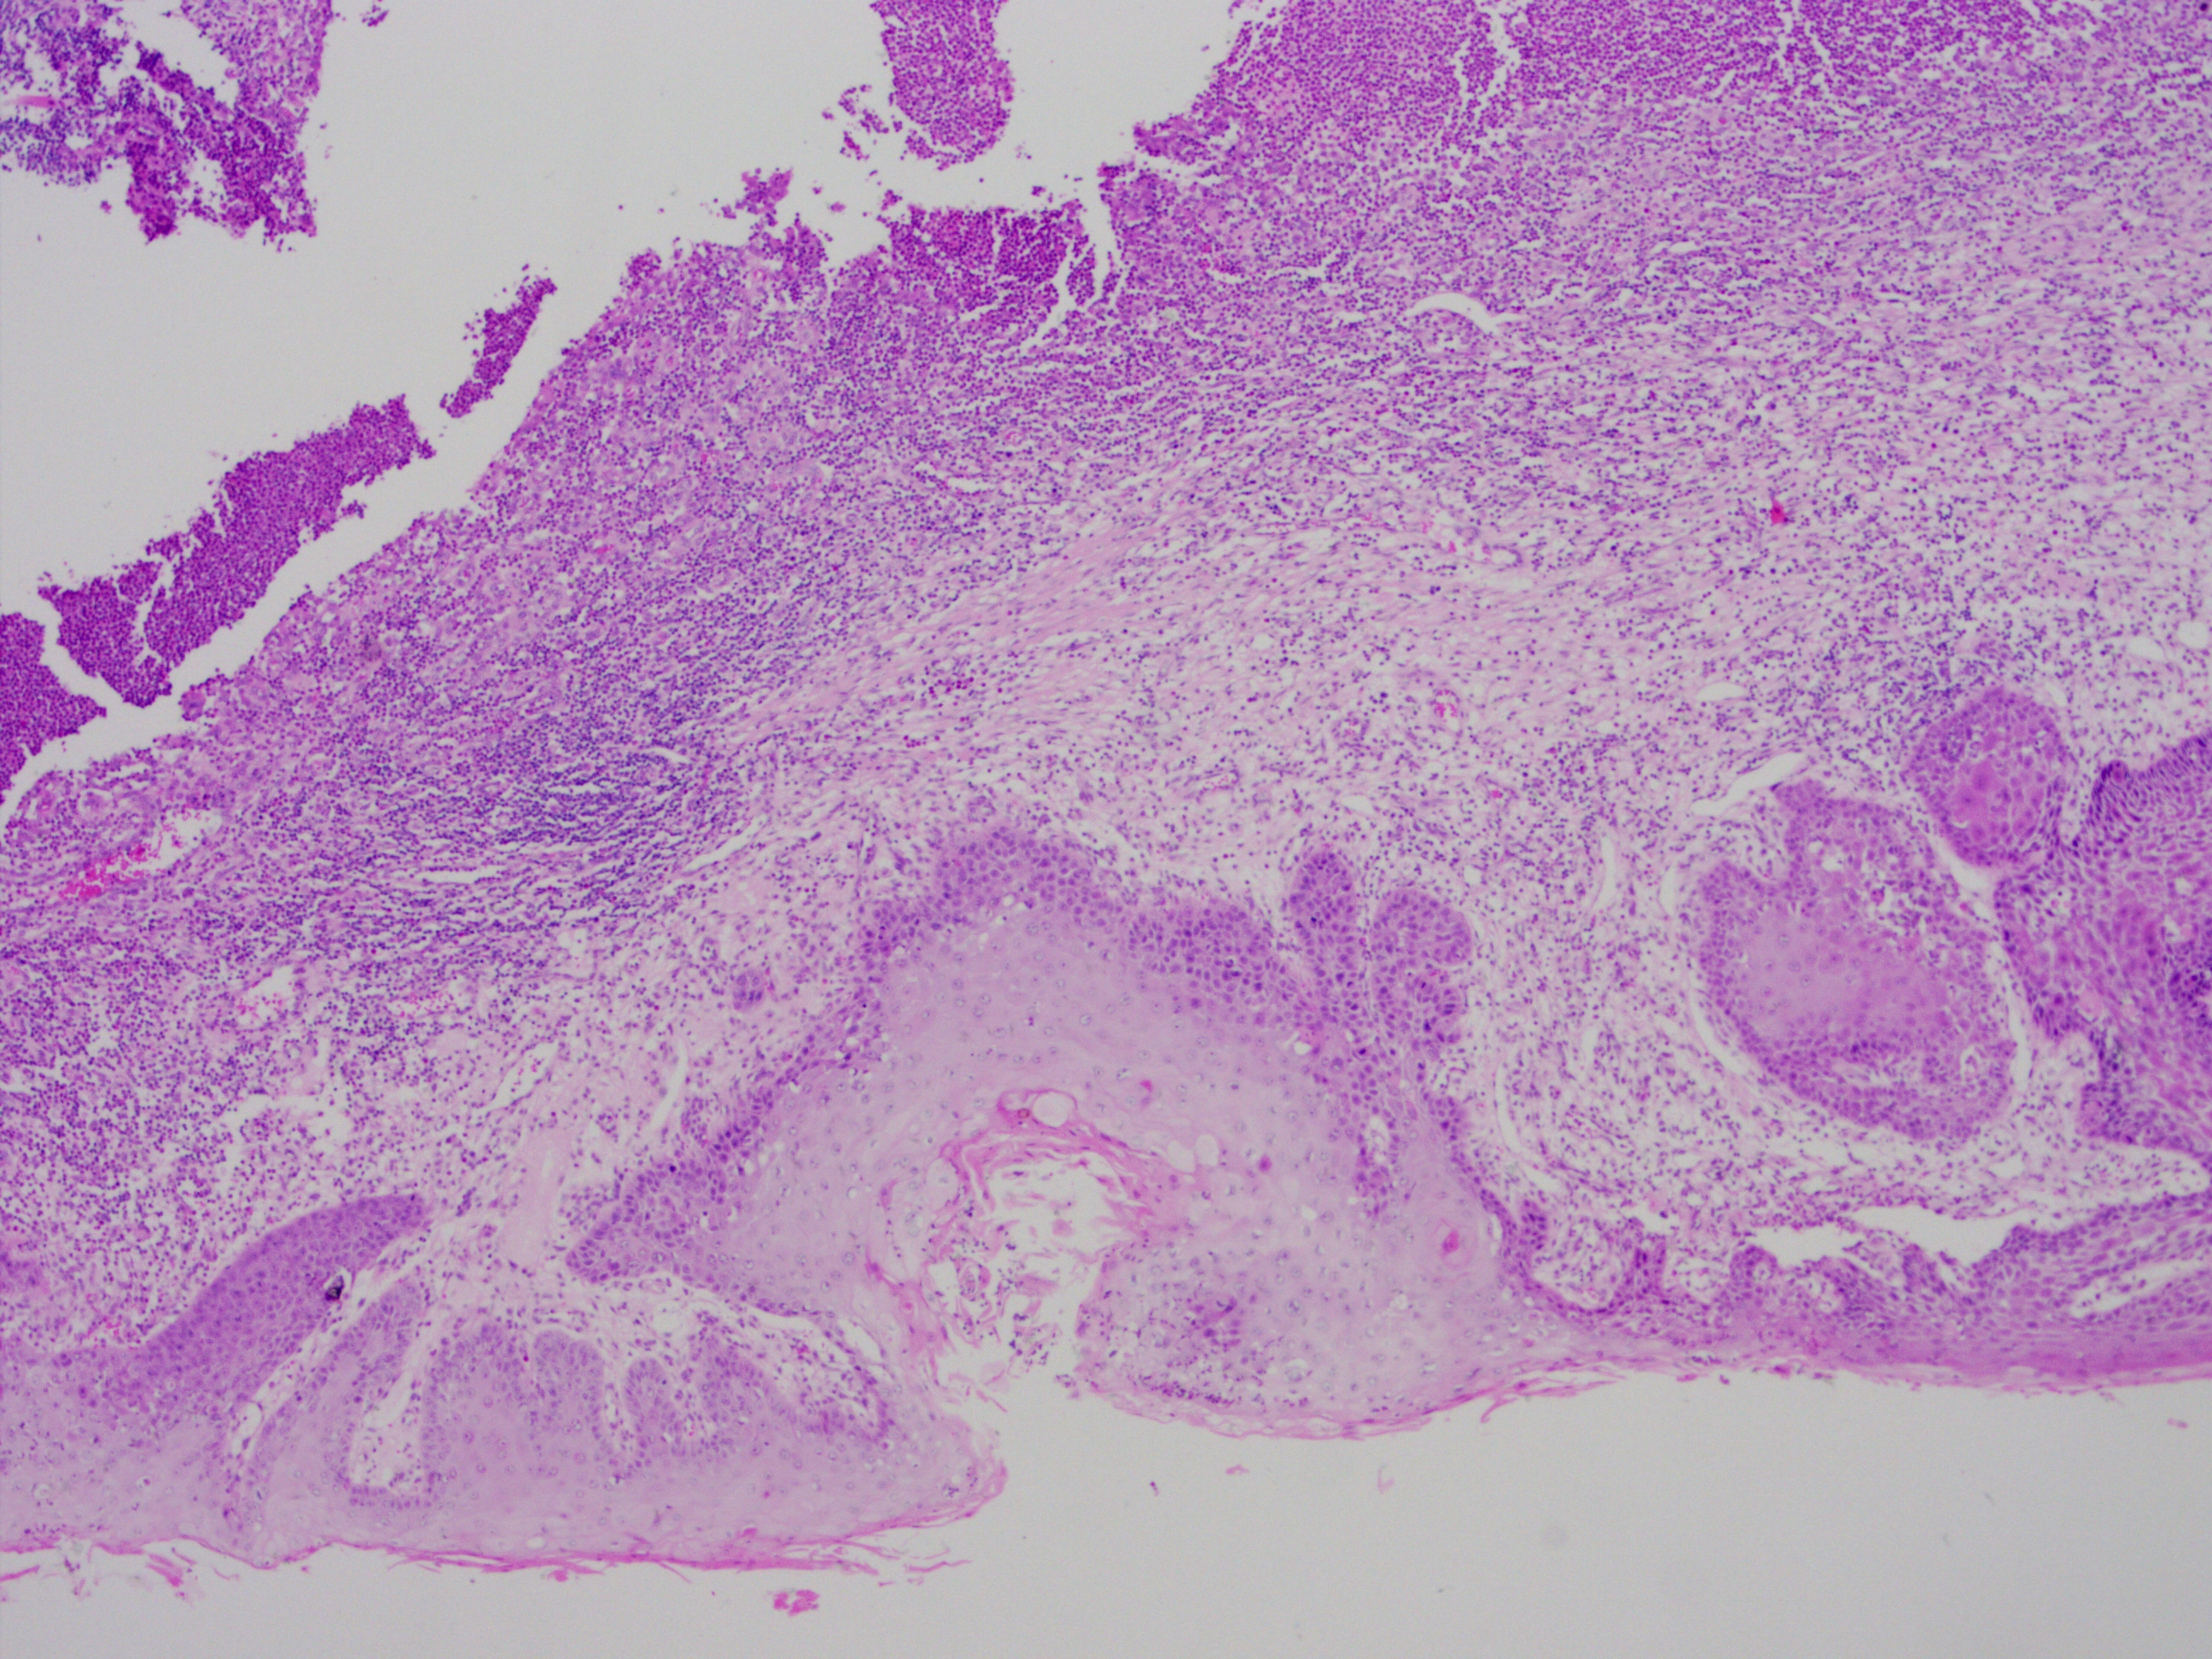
Figure 1. H&E, 4× objective.
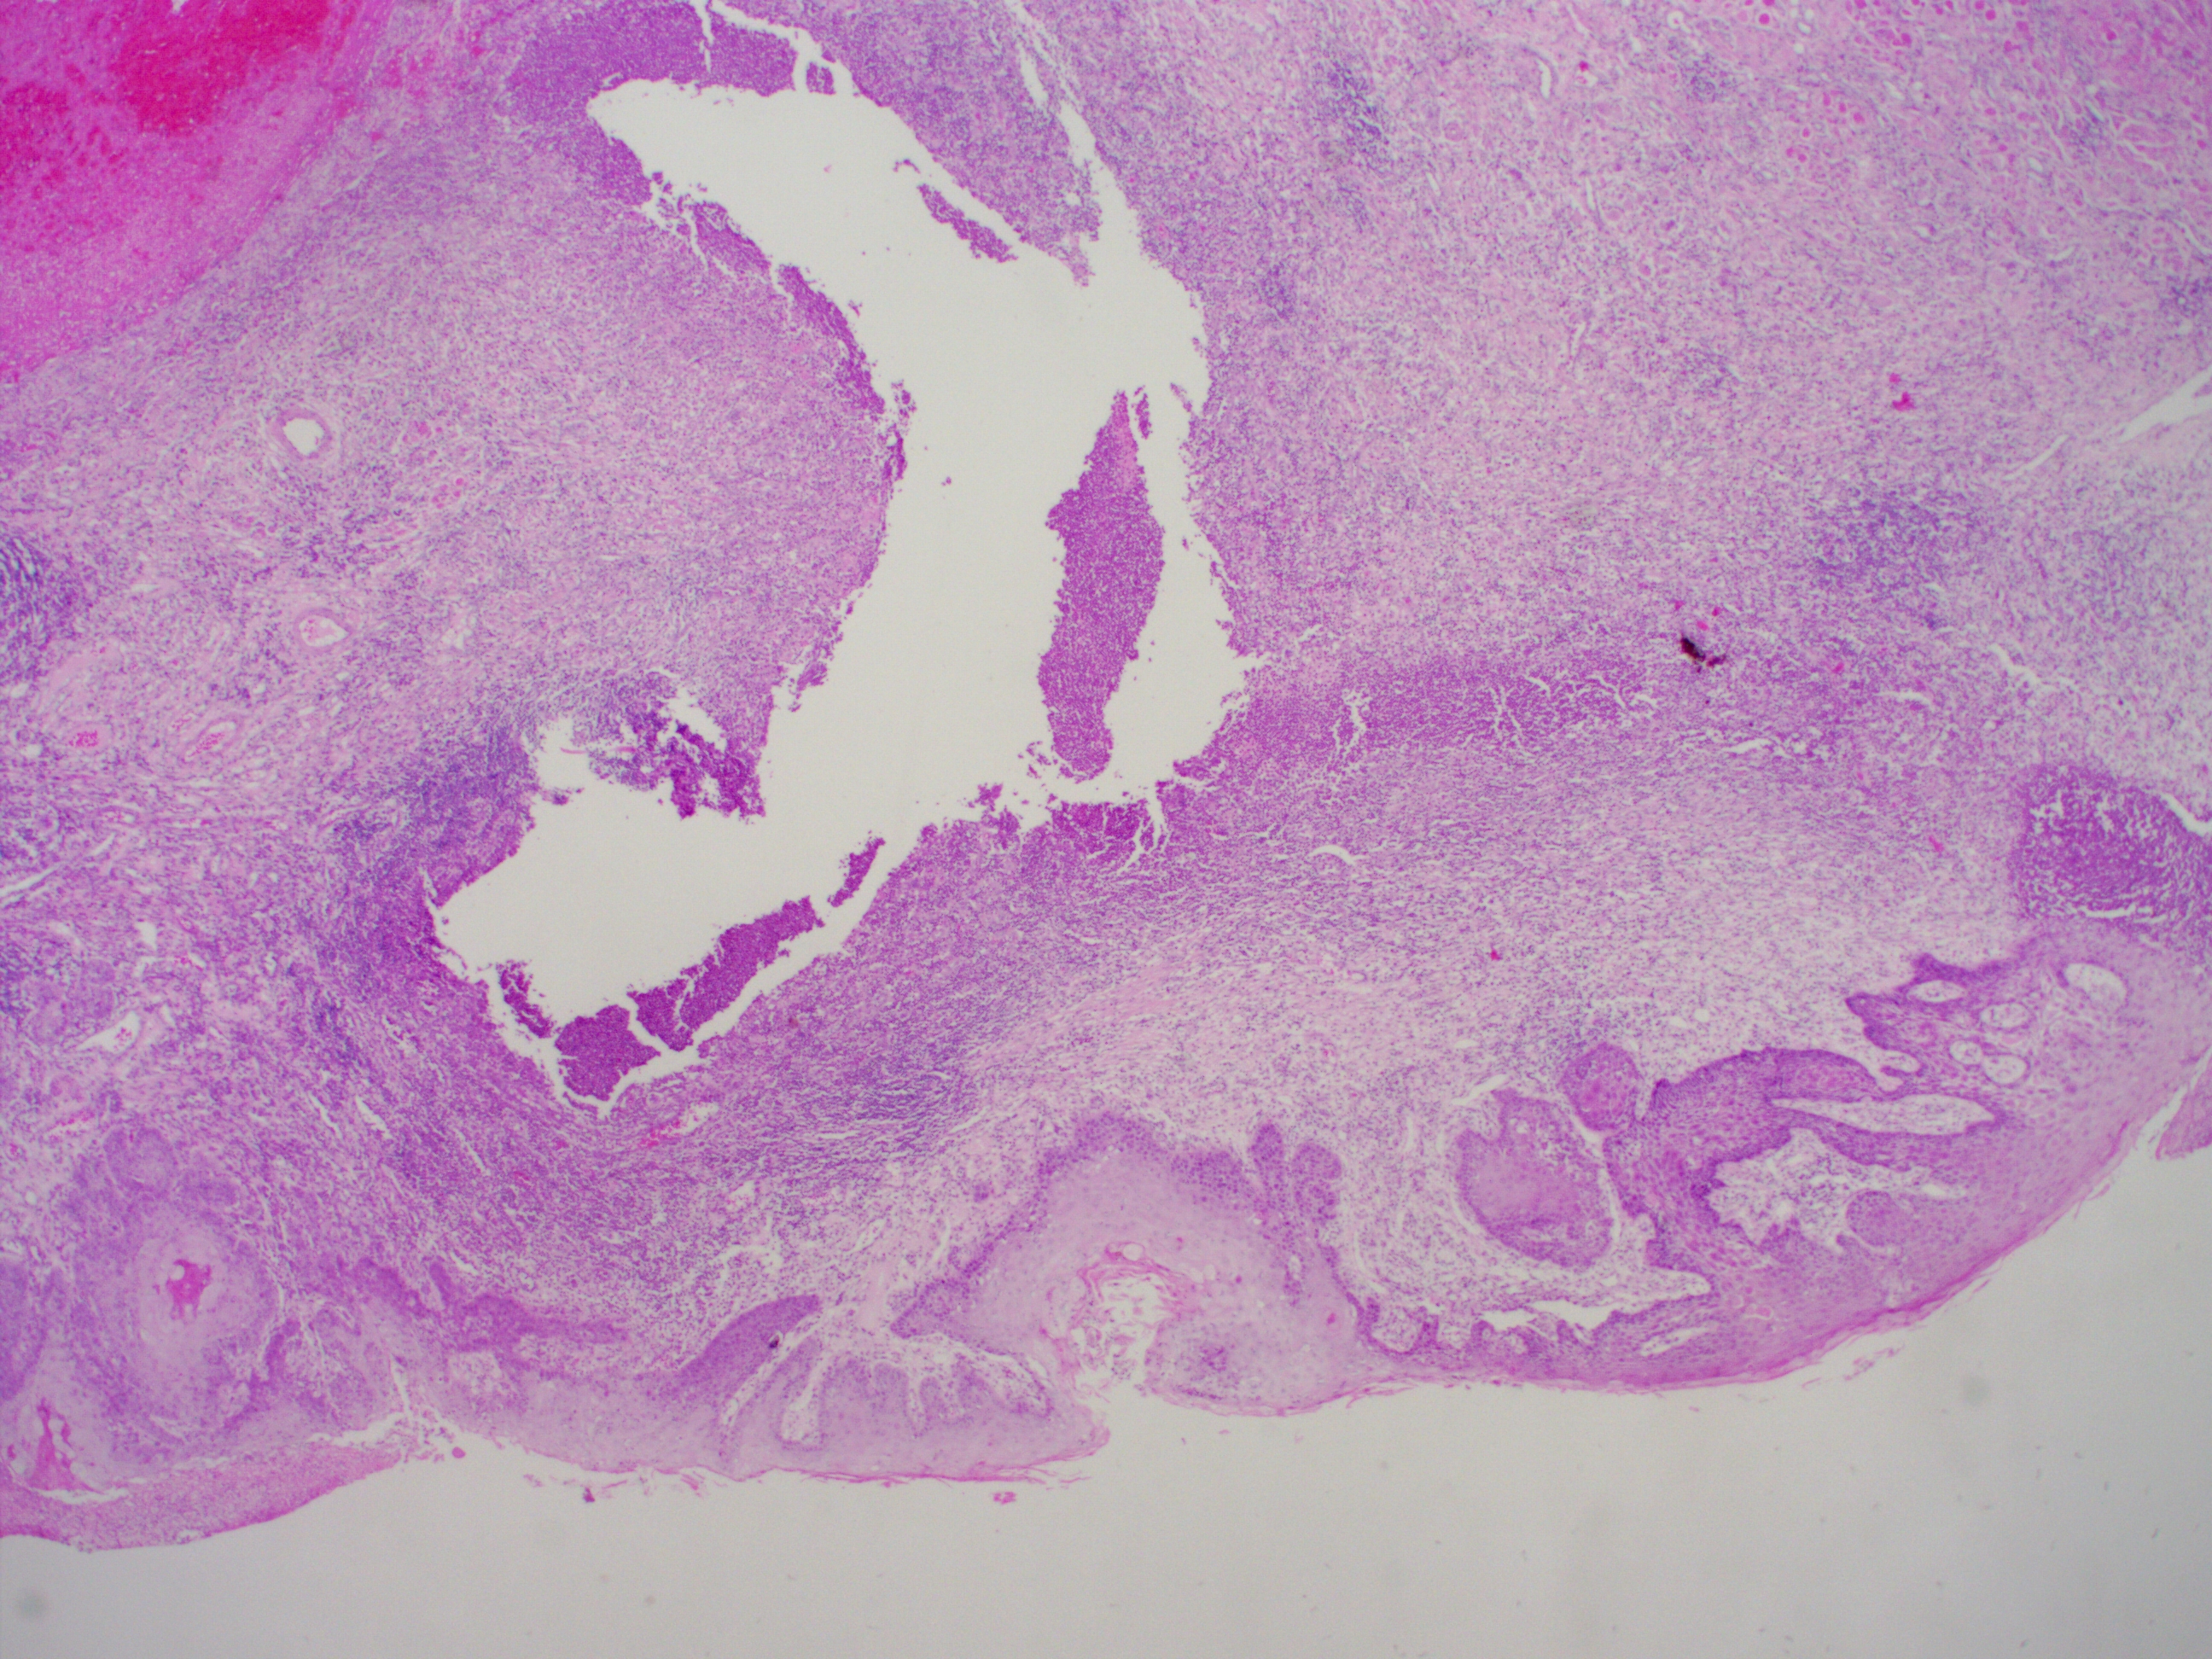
Figure 2. H&E, 2× objective.
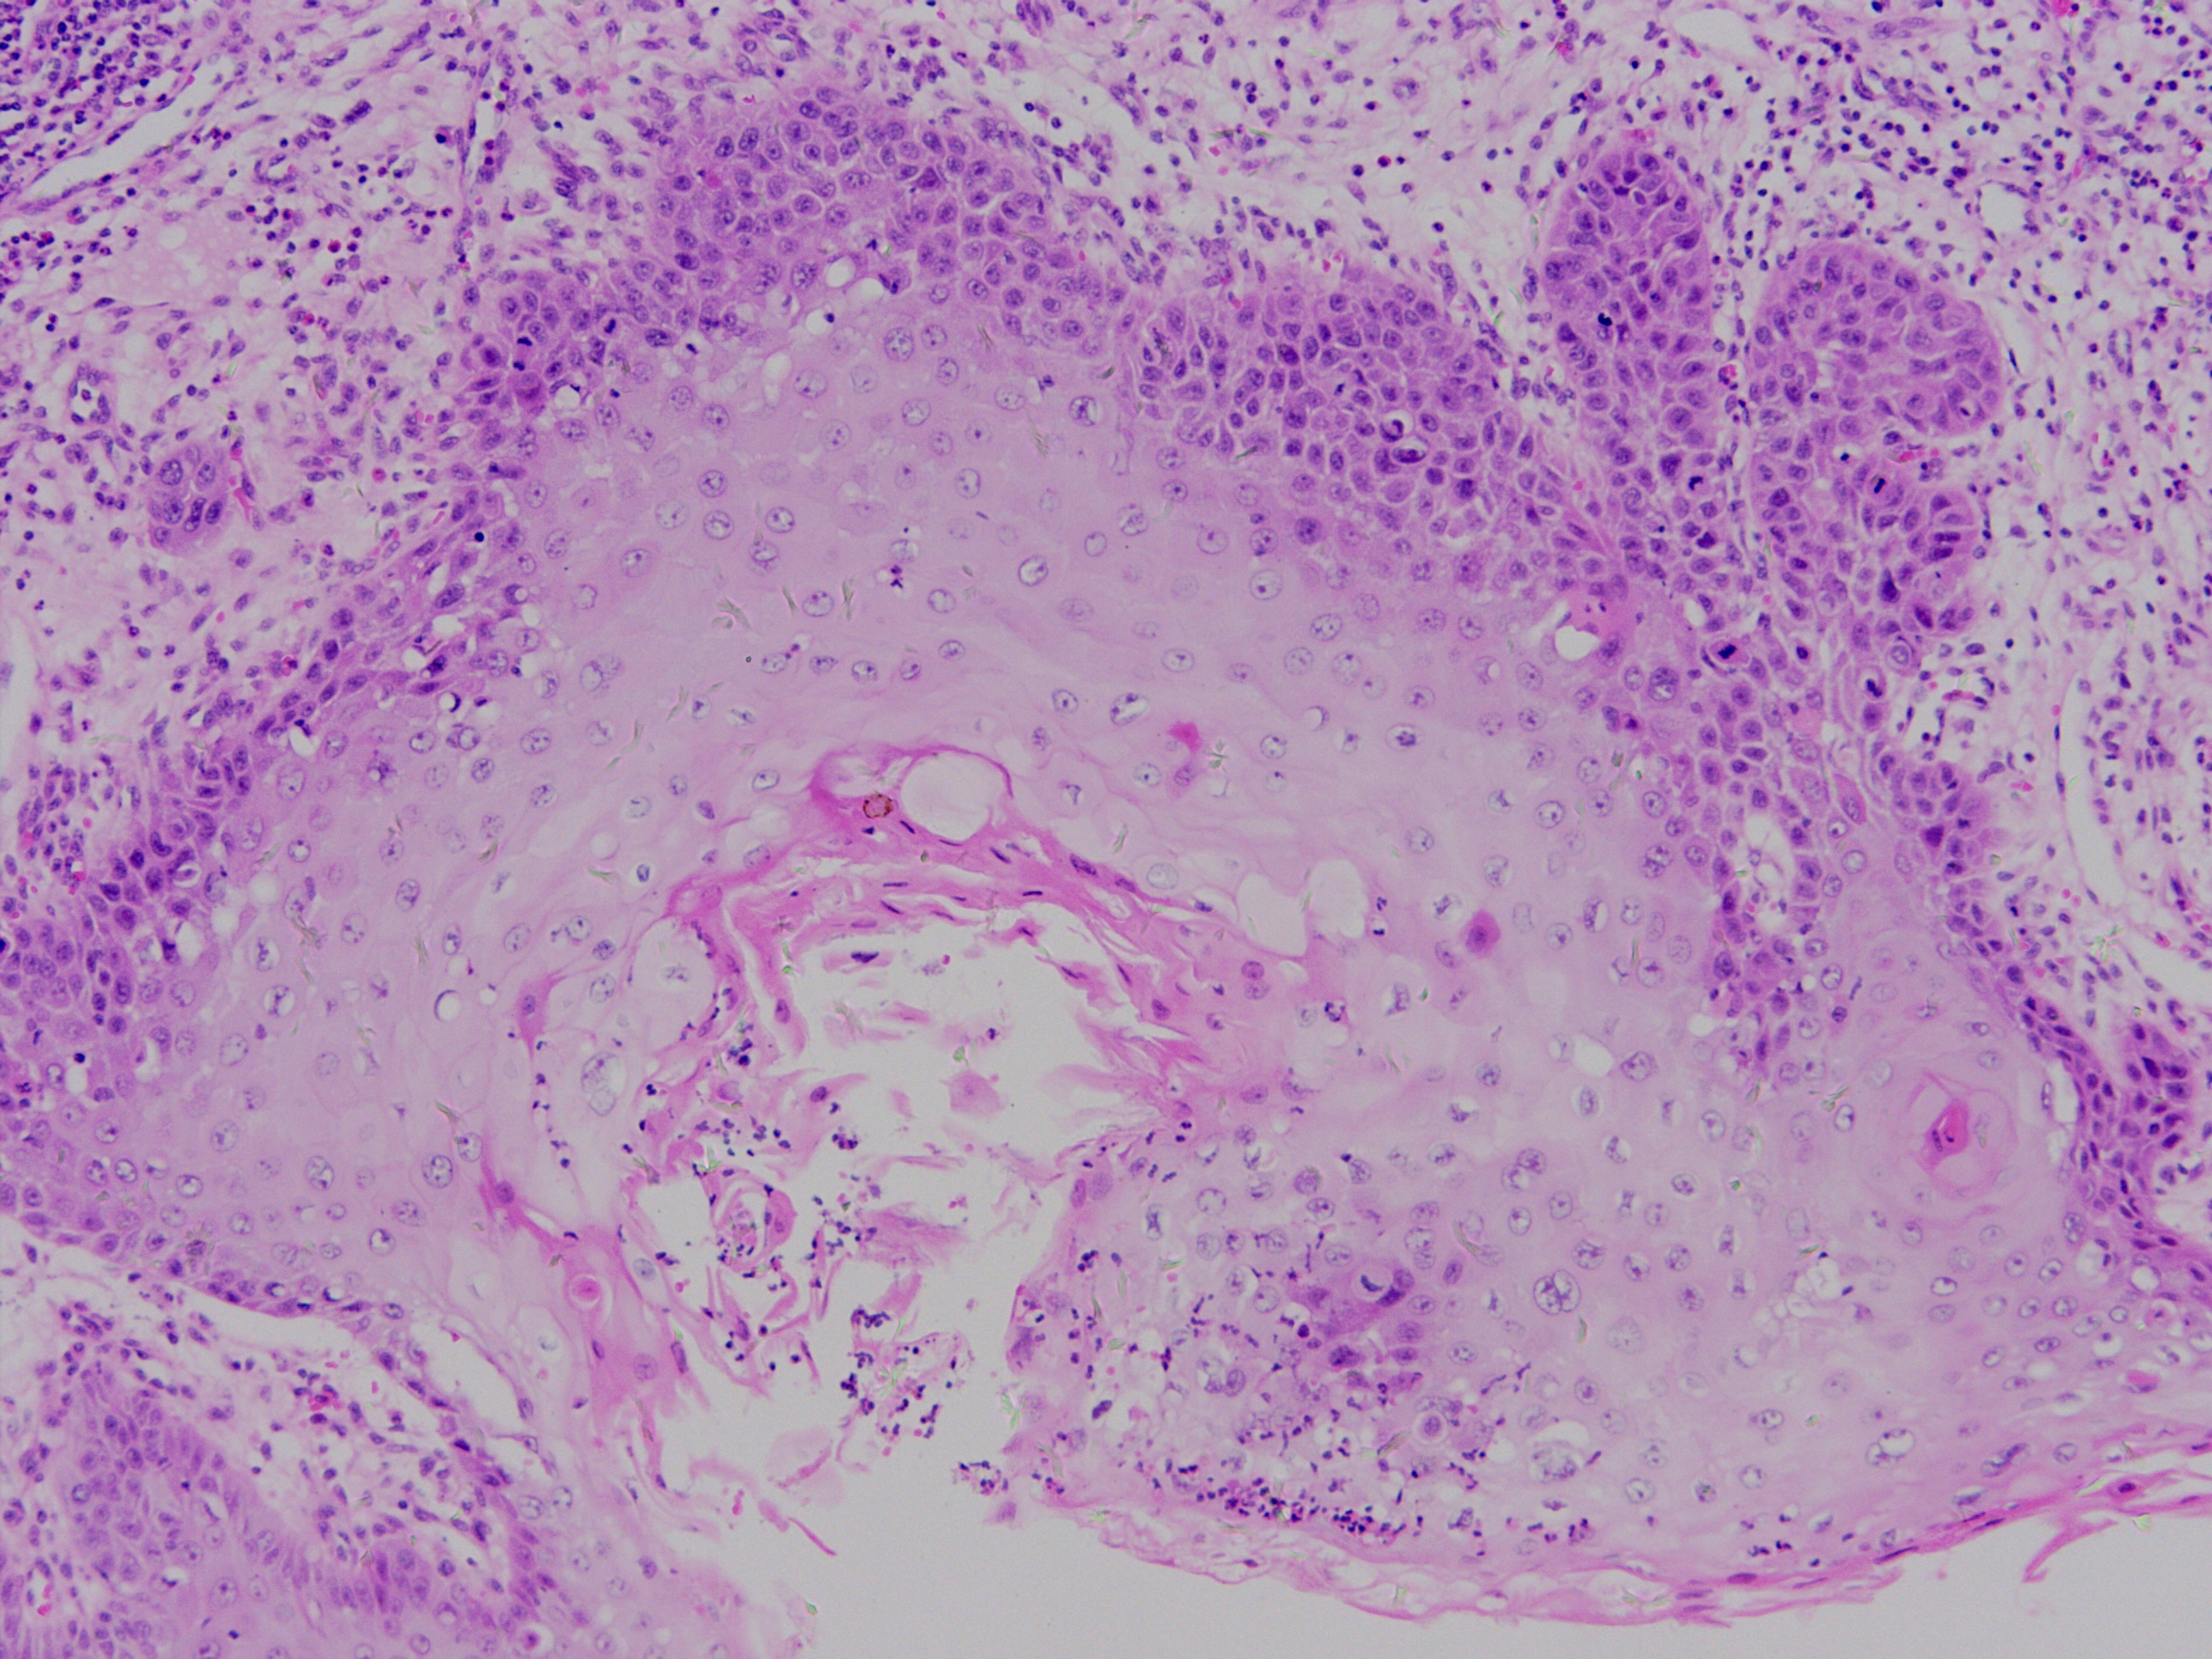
Figure 3. H&E, 10× objective.
Light microscopy, hematoxylin and eosin stain, tissue from the tongue. In view is the lesion.
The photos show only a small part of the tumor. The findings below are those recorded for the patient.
The patient's tumor was reported as oral squamous cell carcinoma, well differentiated. The record does not list perineural invasion, intravascular tumor emboli or metastasis to head and neck lymph nodes. The surgical margin was clear of tumor.